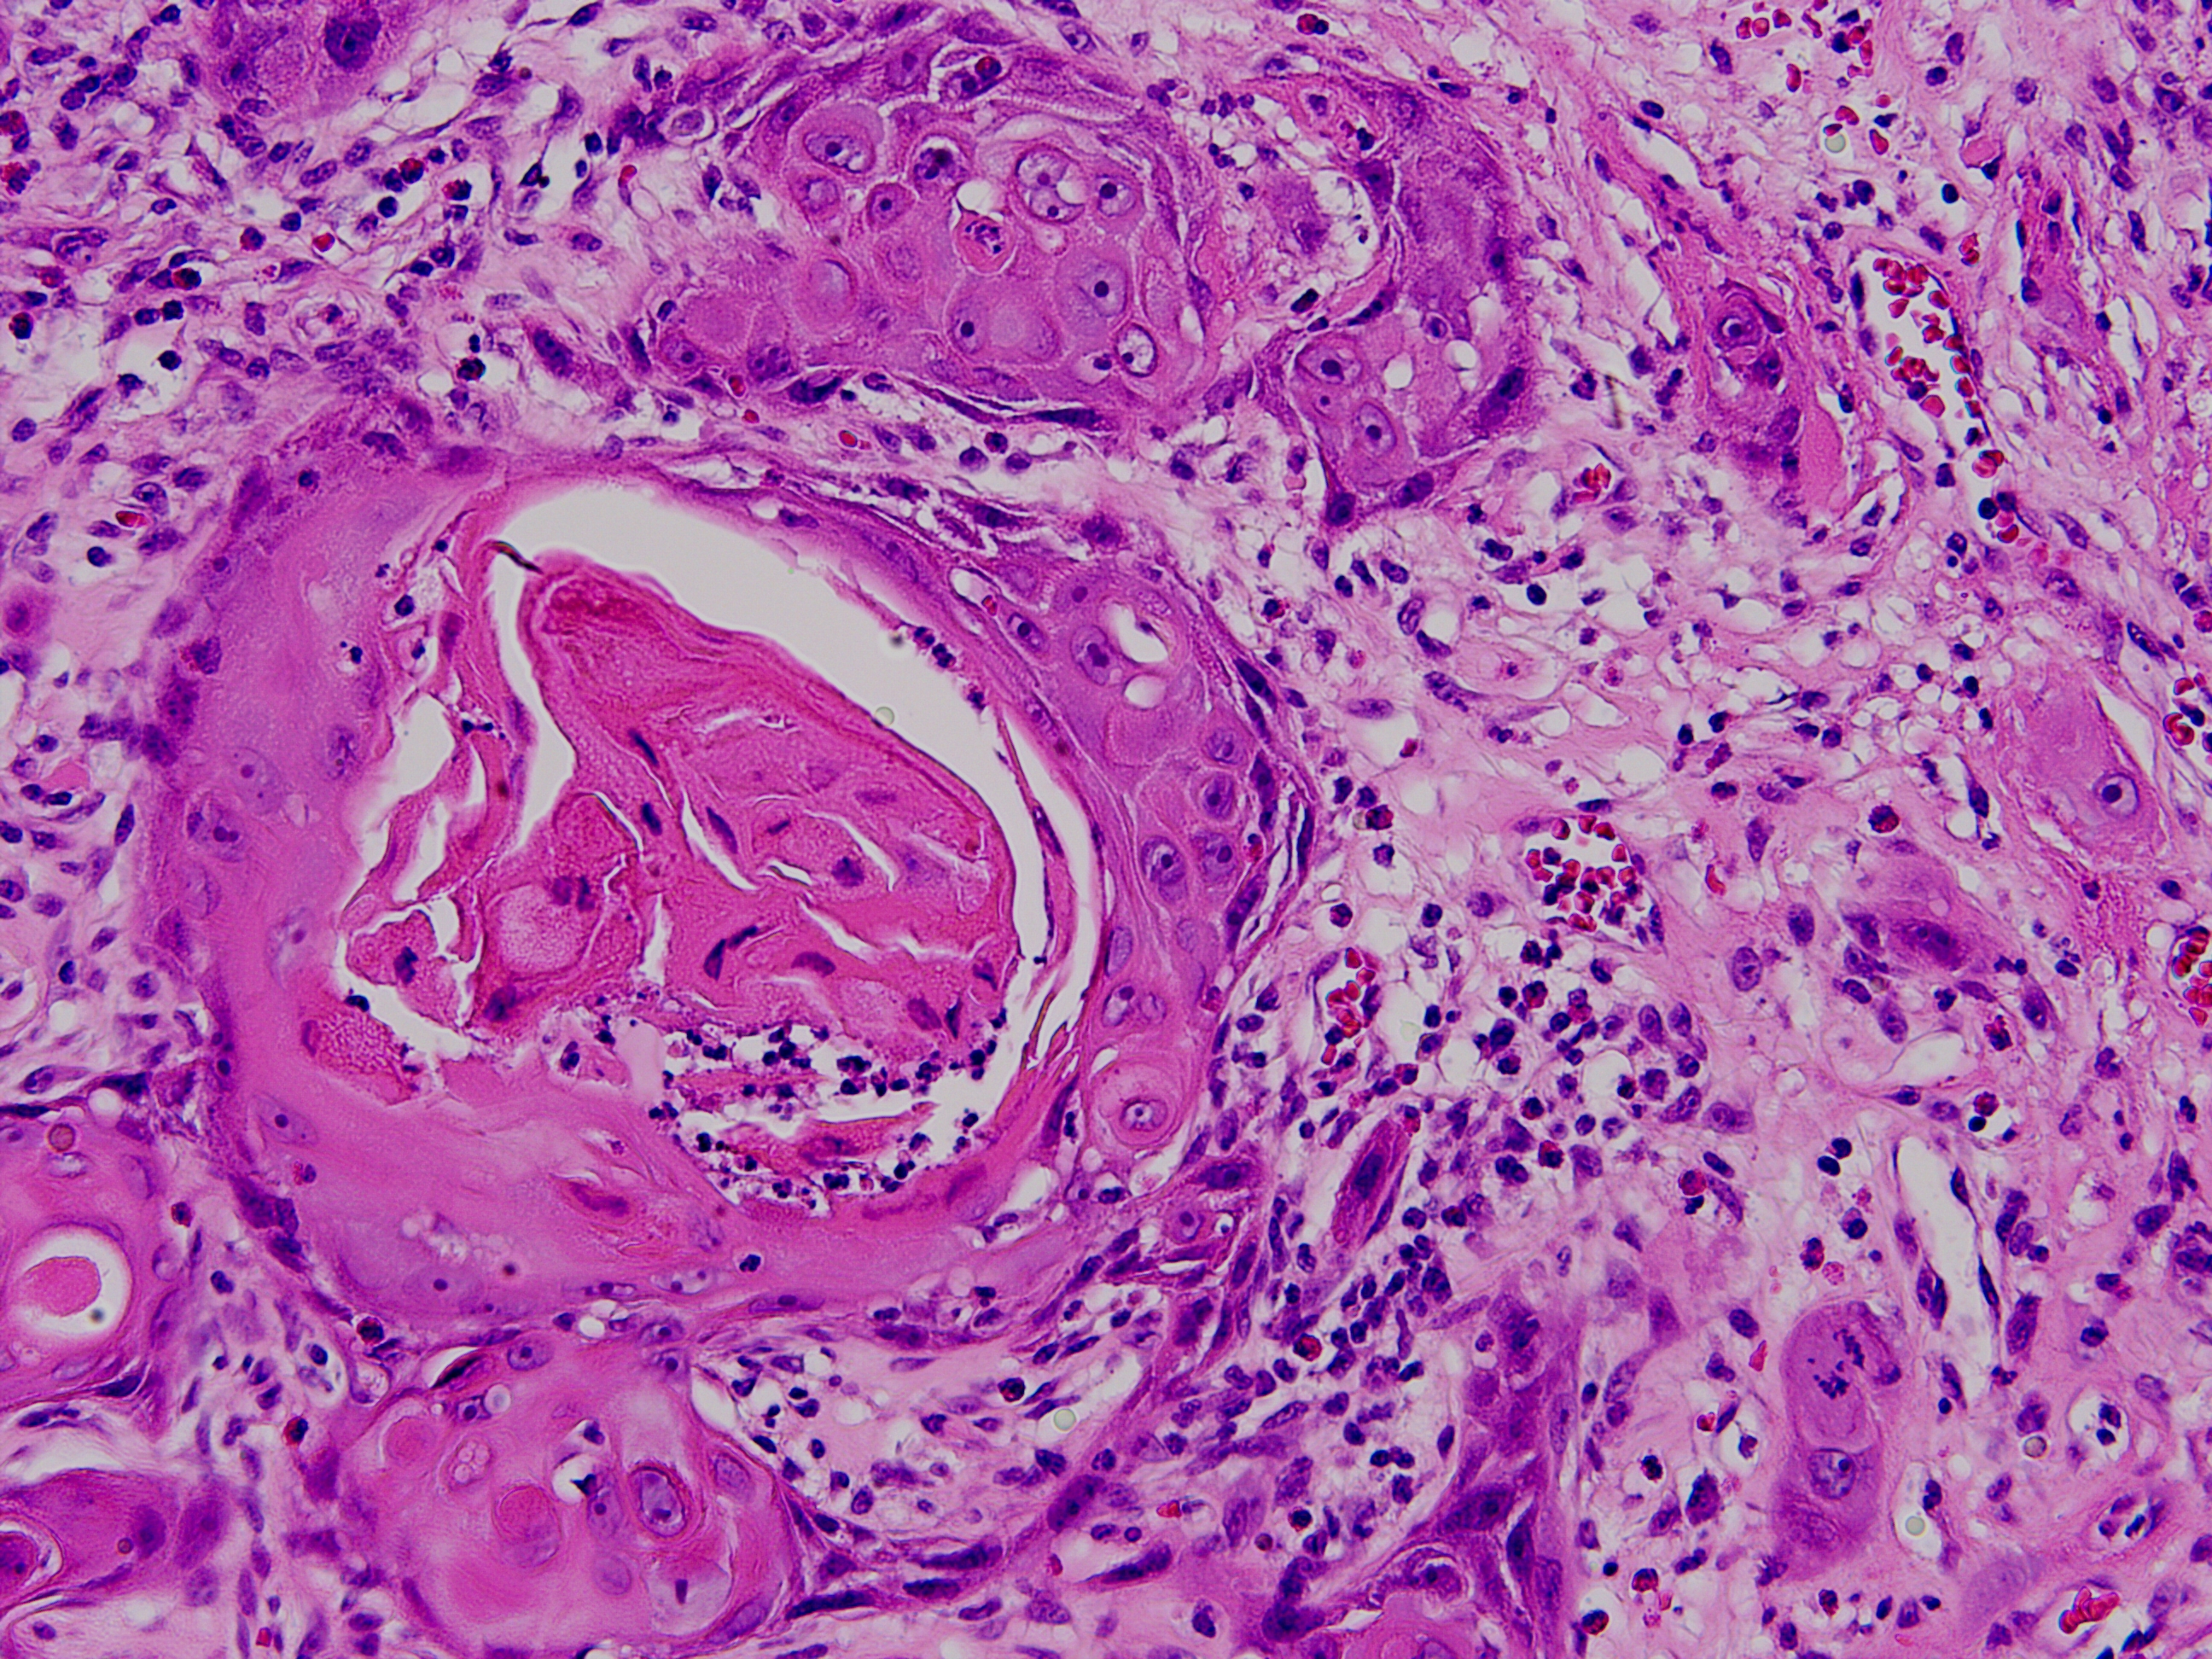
Figure 1. H&E, total magnification 200×.
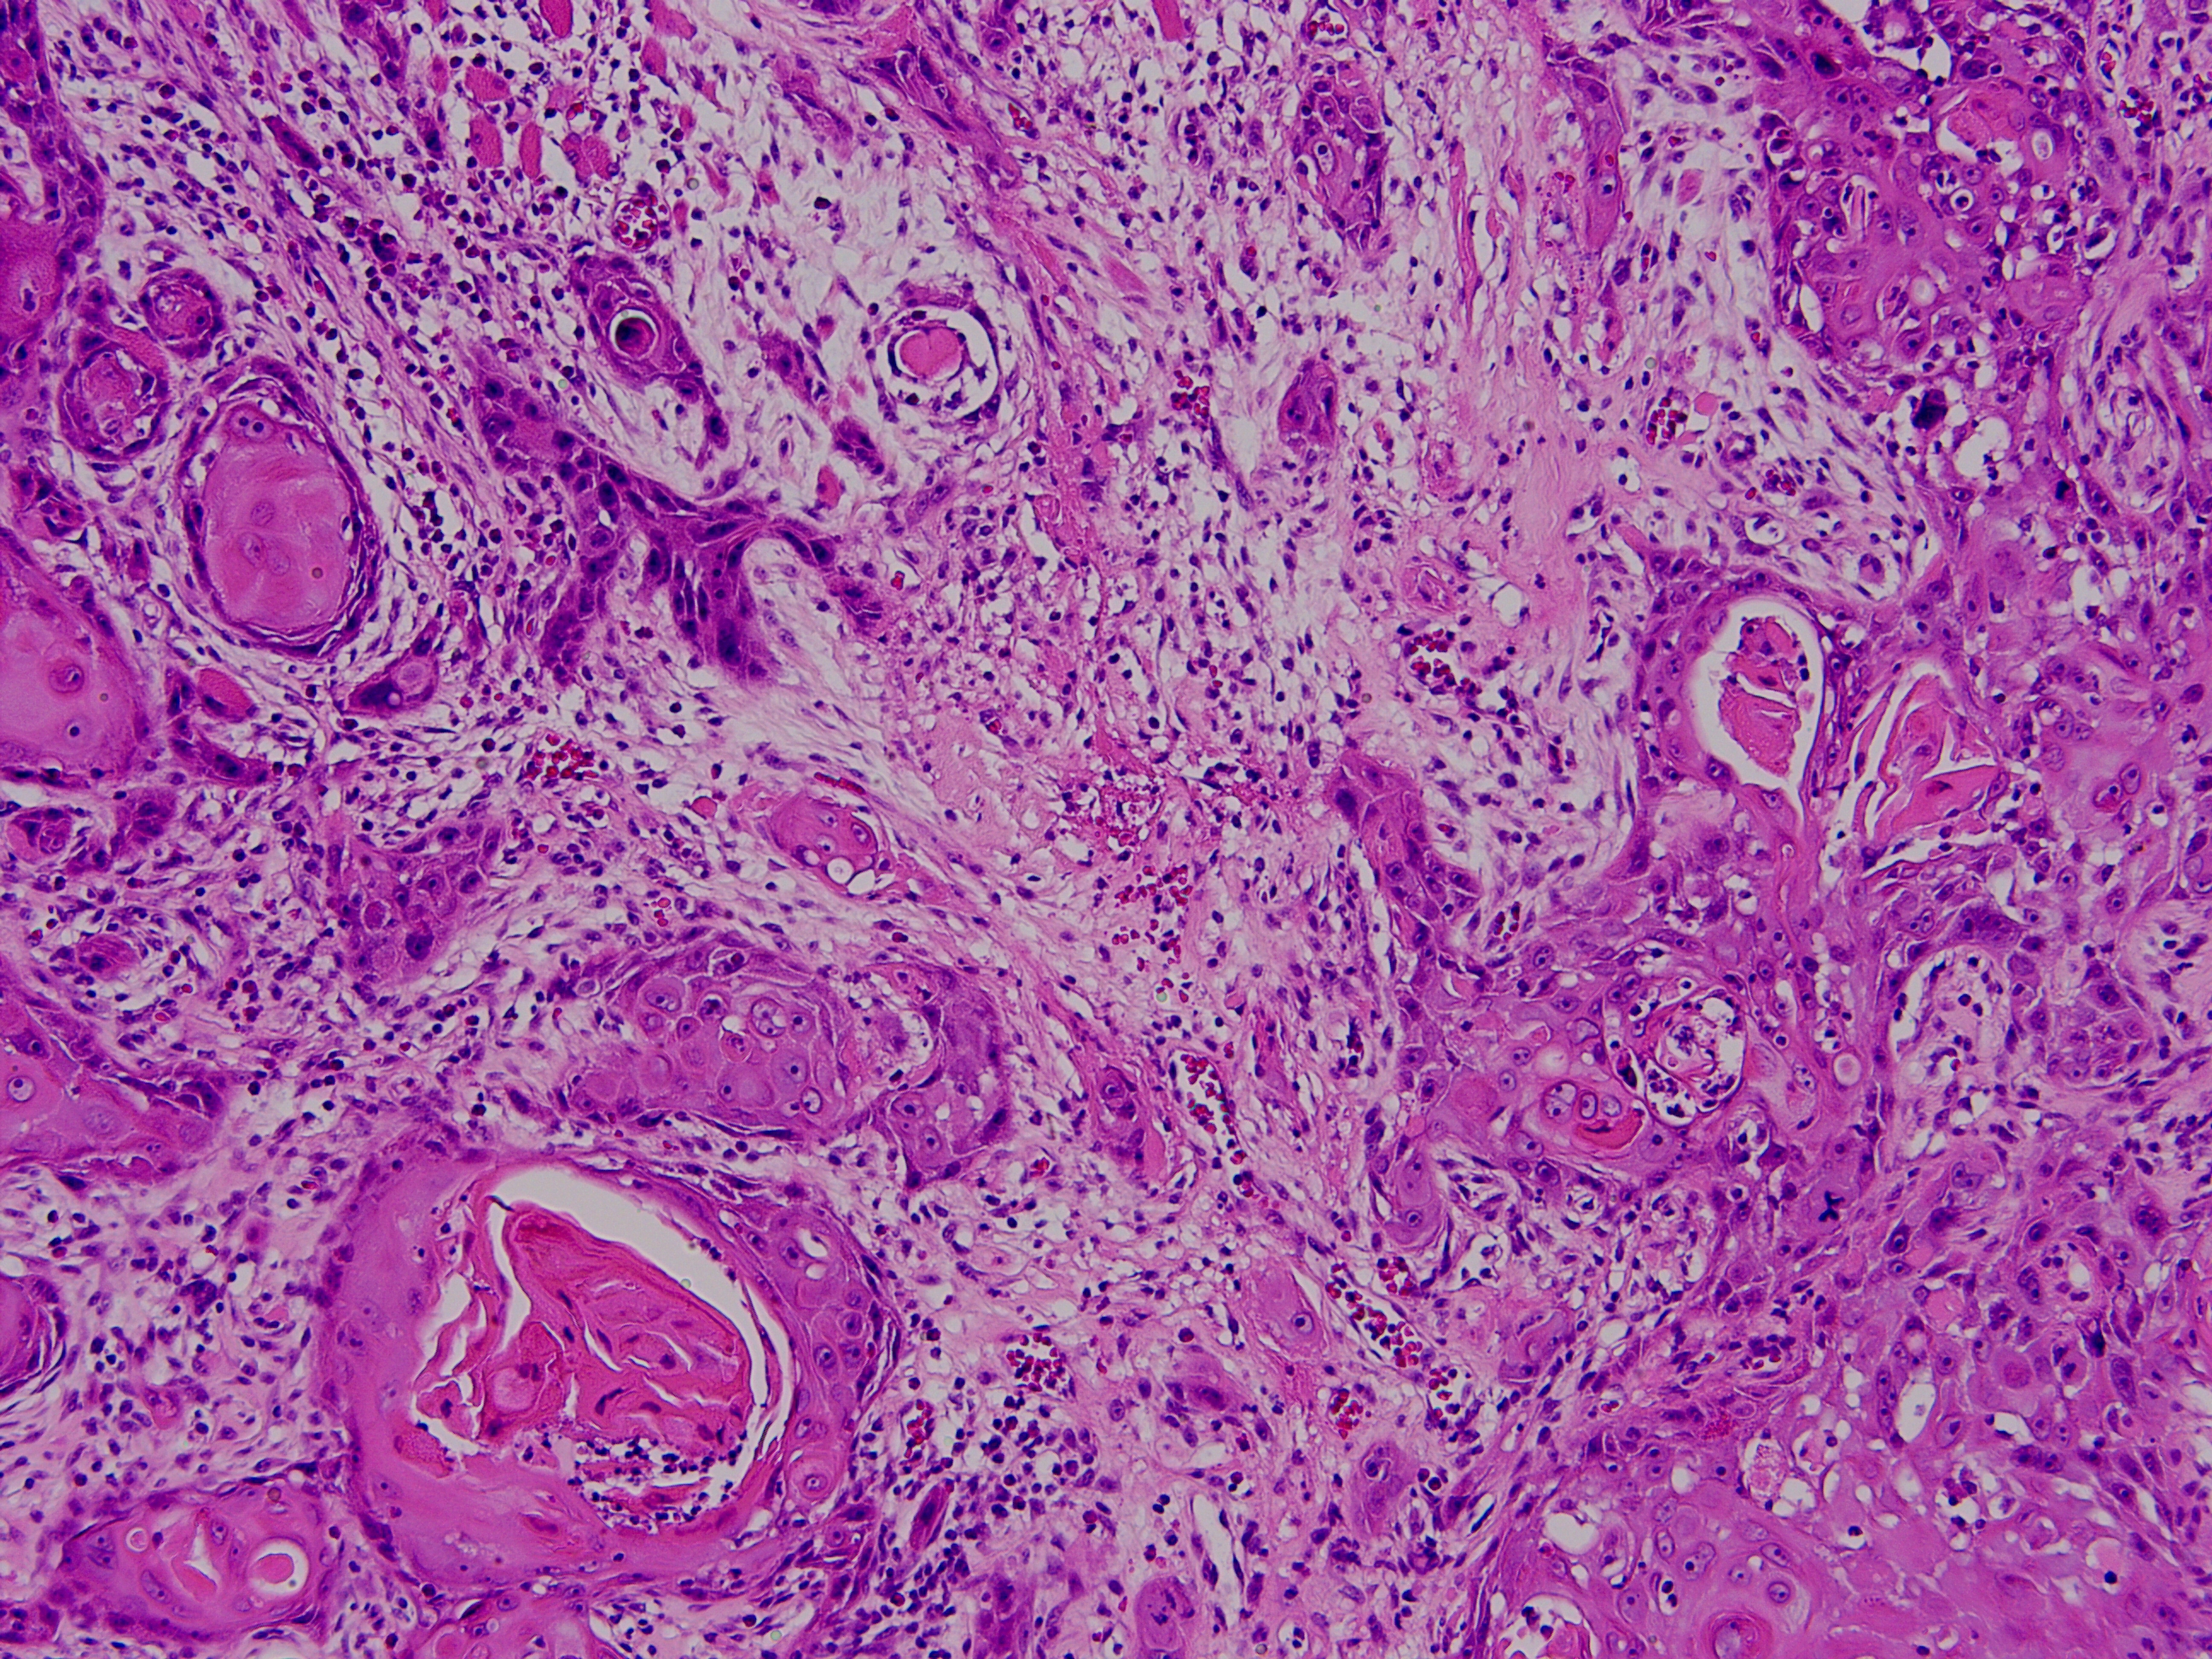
Figure 2. H&E, total magnification 100×.
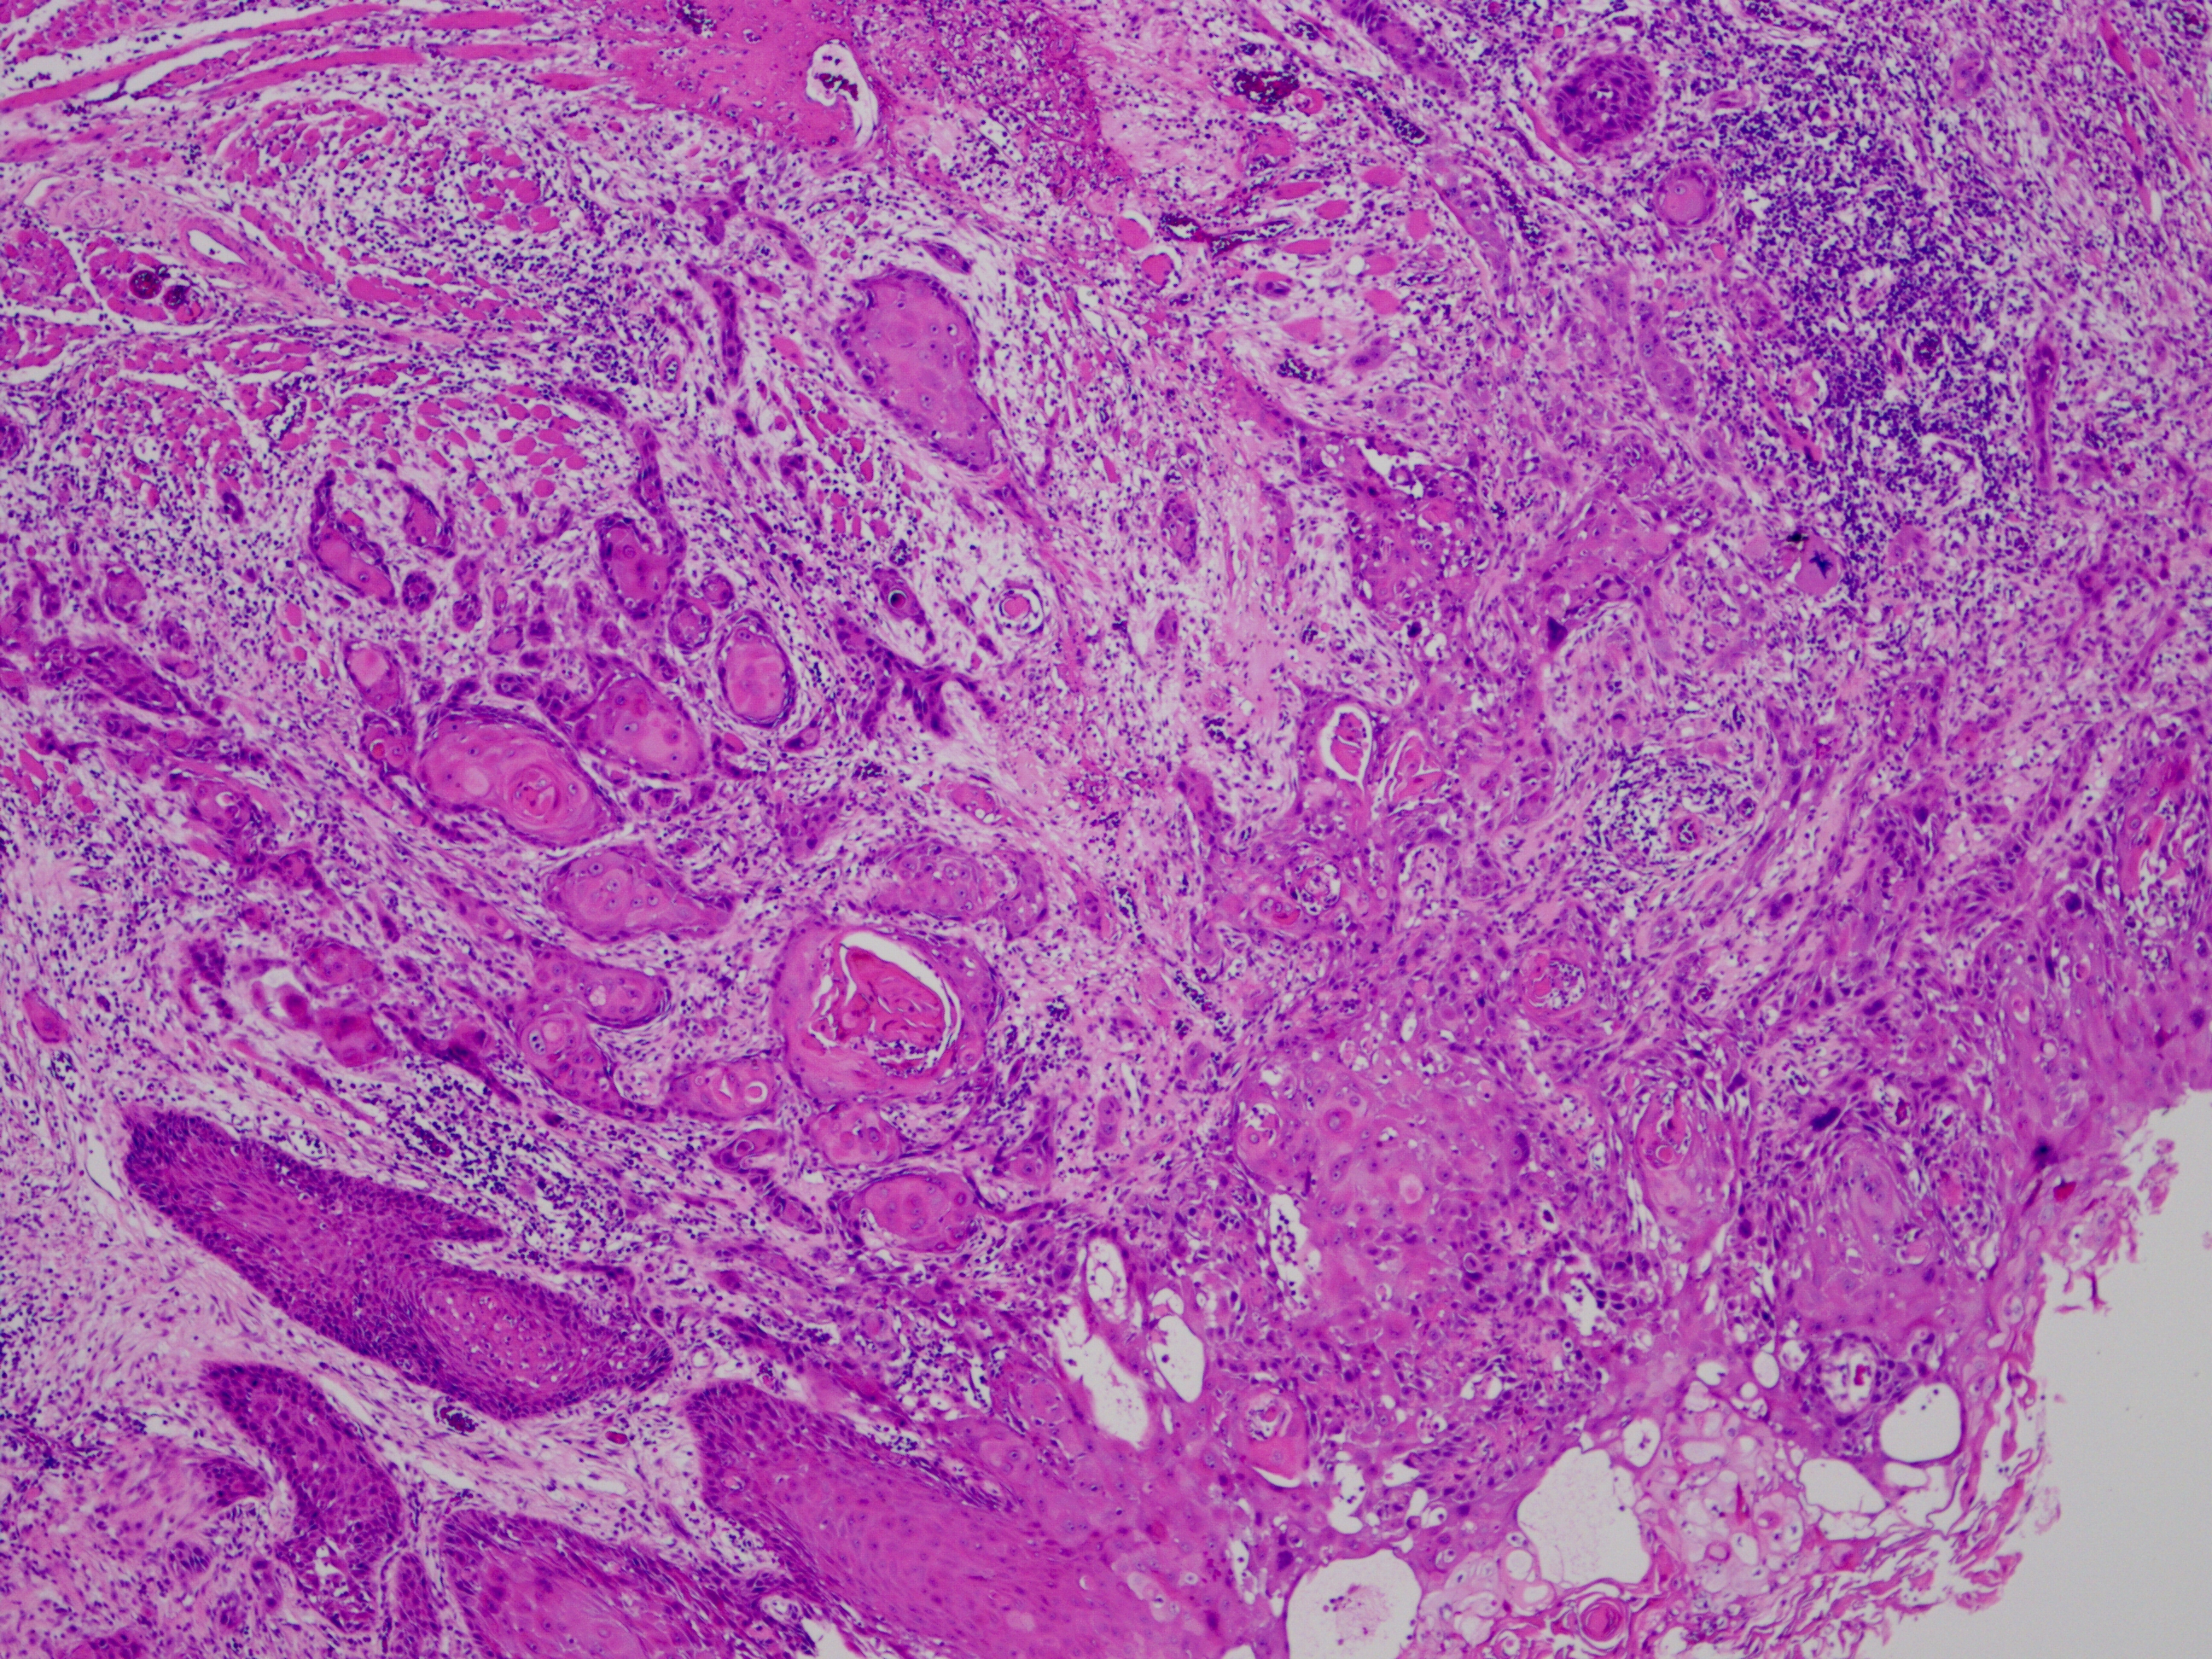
Figure 3. H&E, total magnification 40×.
Formalin-fixed, paraffin-embedded tissue from the tongue, stained with H&E; three microscope photos from the tumor.
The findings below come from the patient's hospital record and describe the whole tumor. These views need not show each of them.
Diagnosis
Moderately differentiated squamous cell carcinoma of the tongue.
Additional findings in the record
The record shows no vascular invasion, perineural invasion or lymph node metastasis. The surgical margin was clear of tumor.